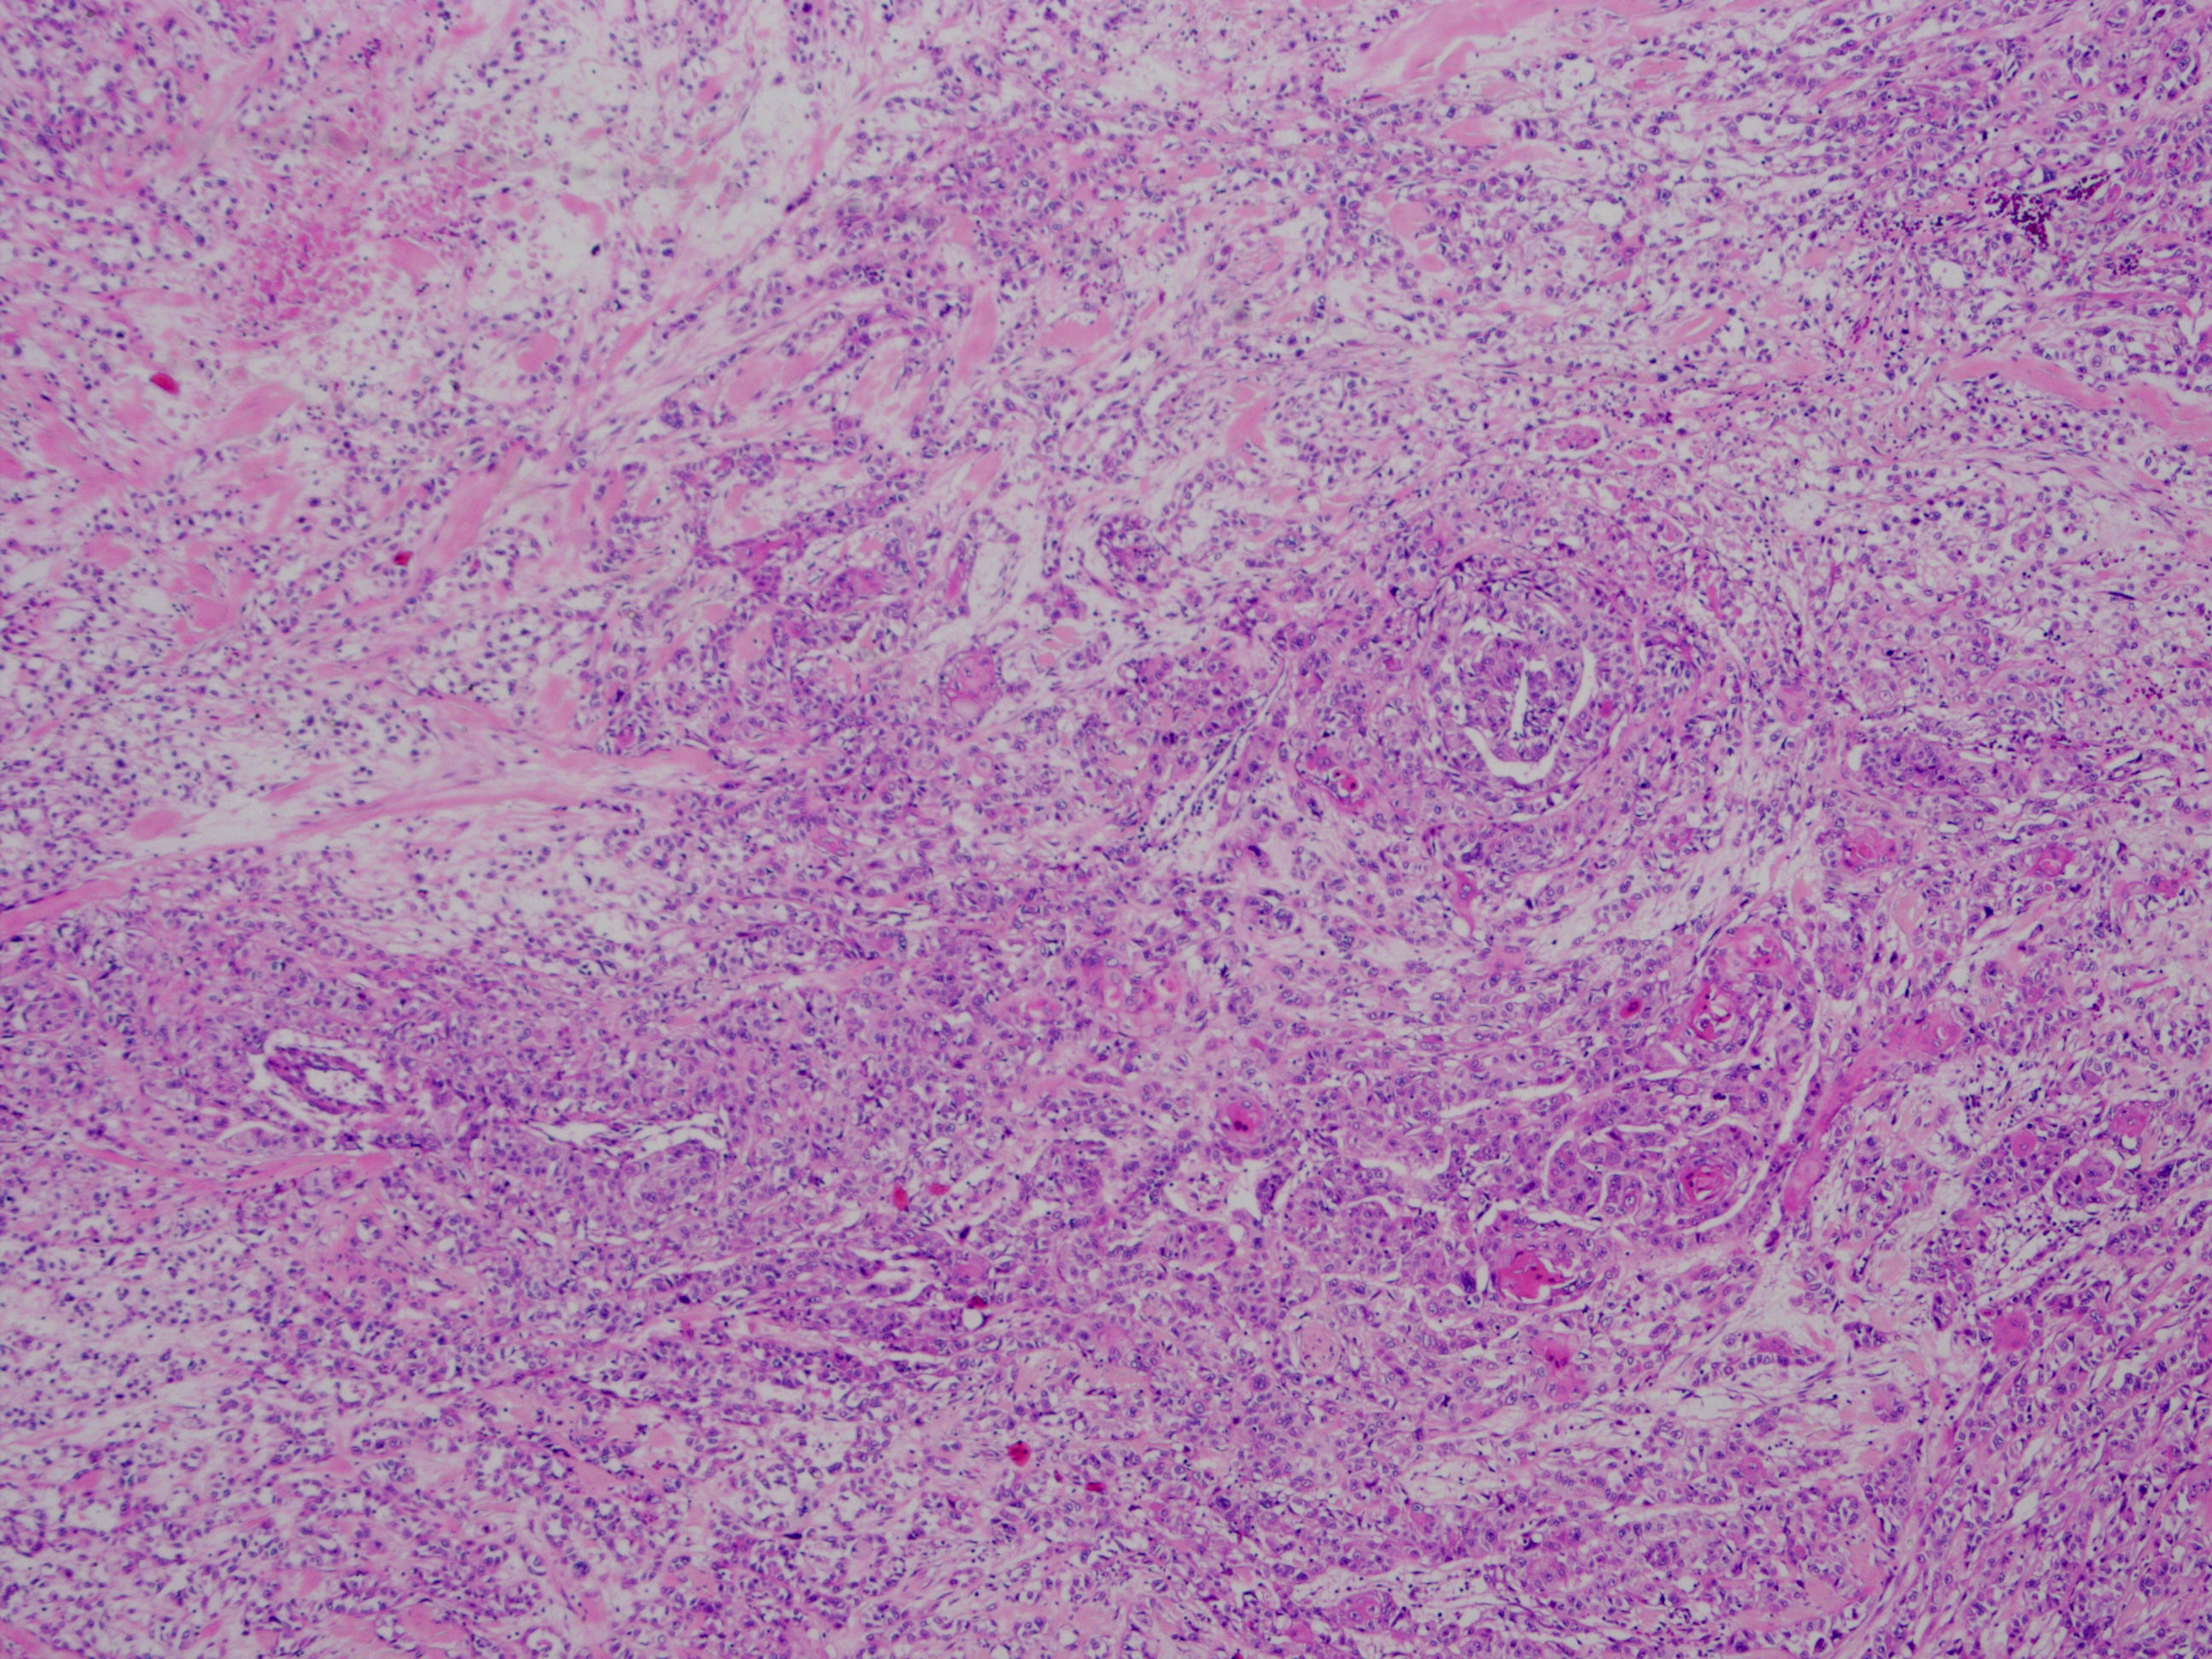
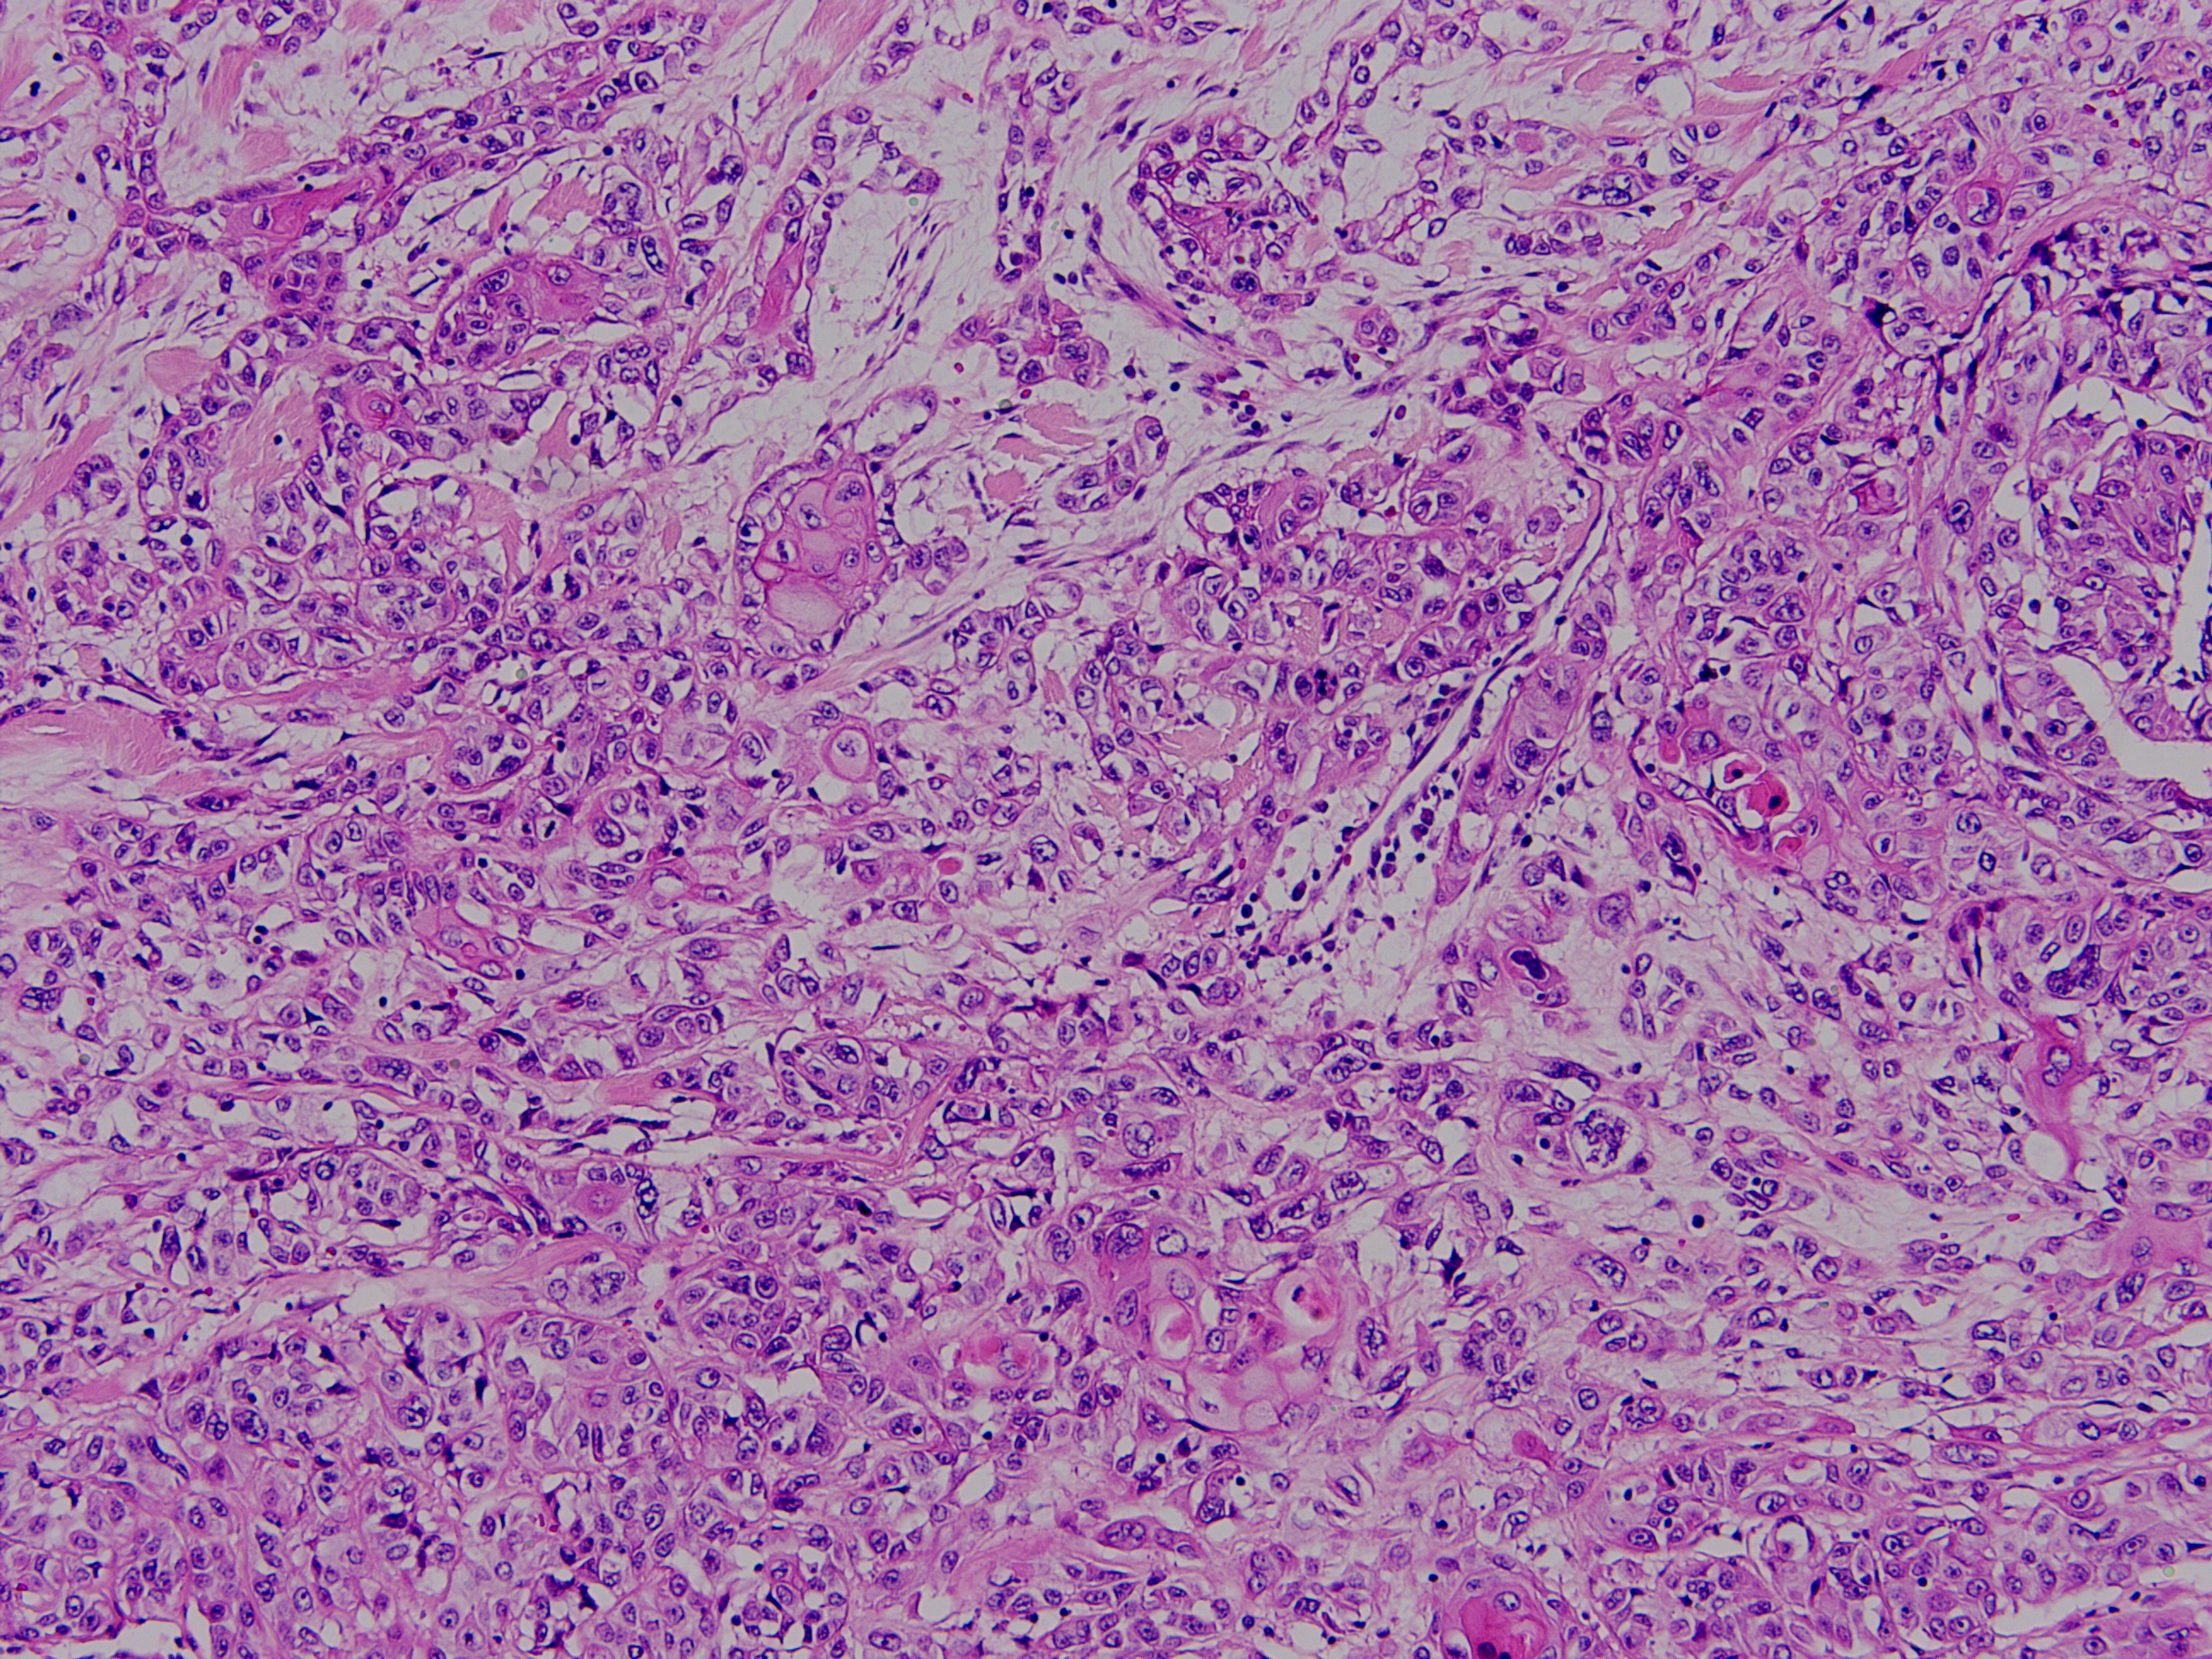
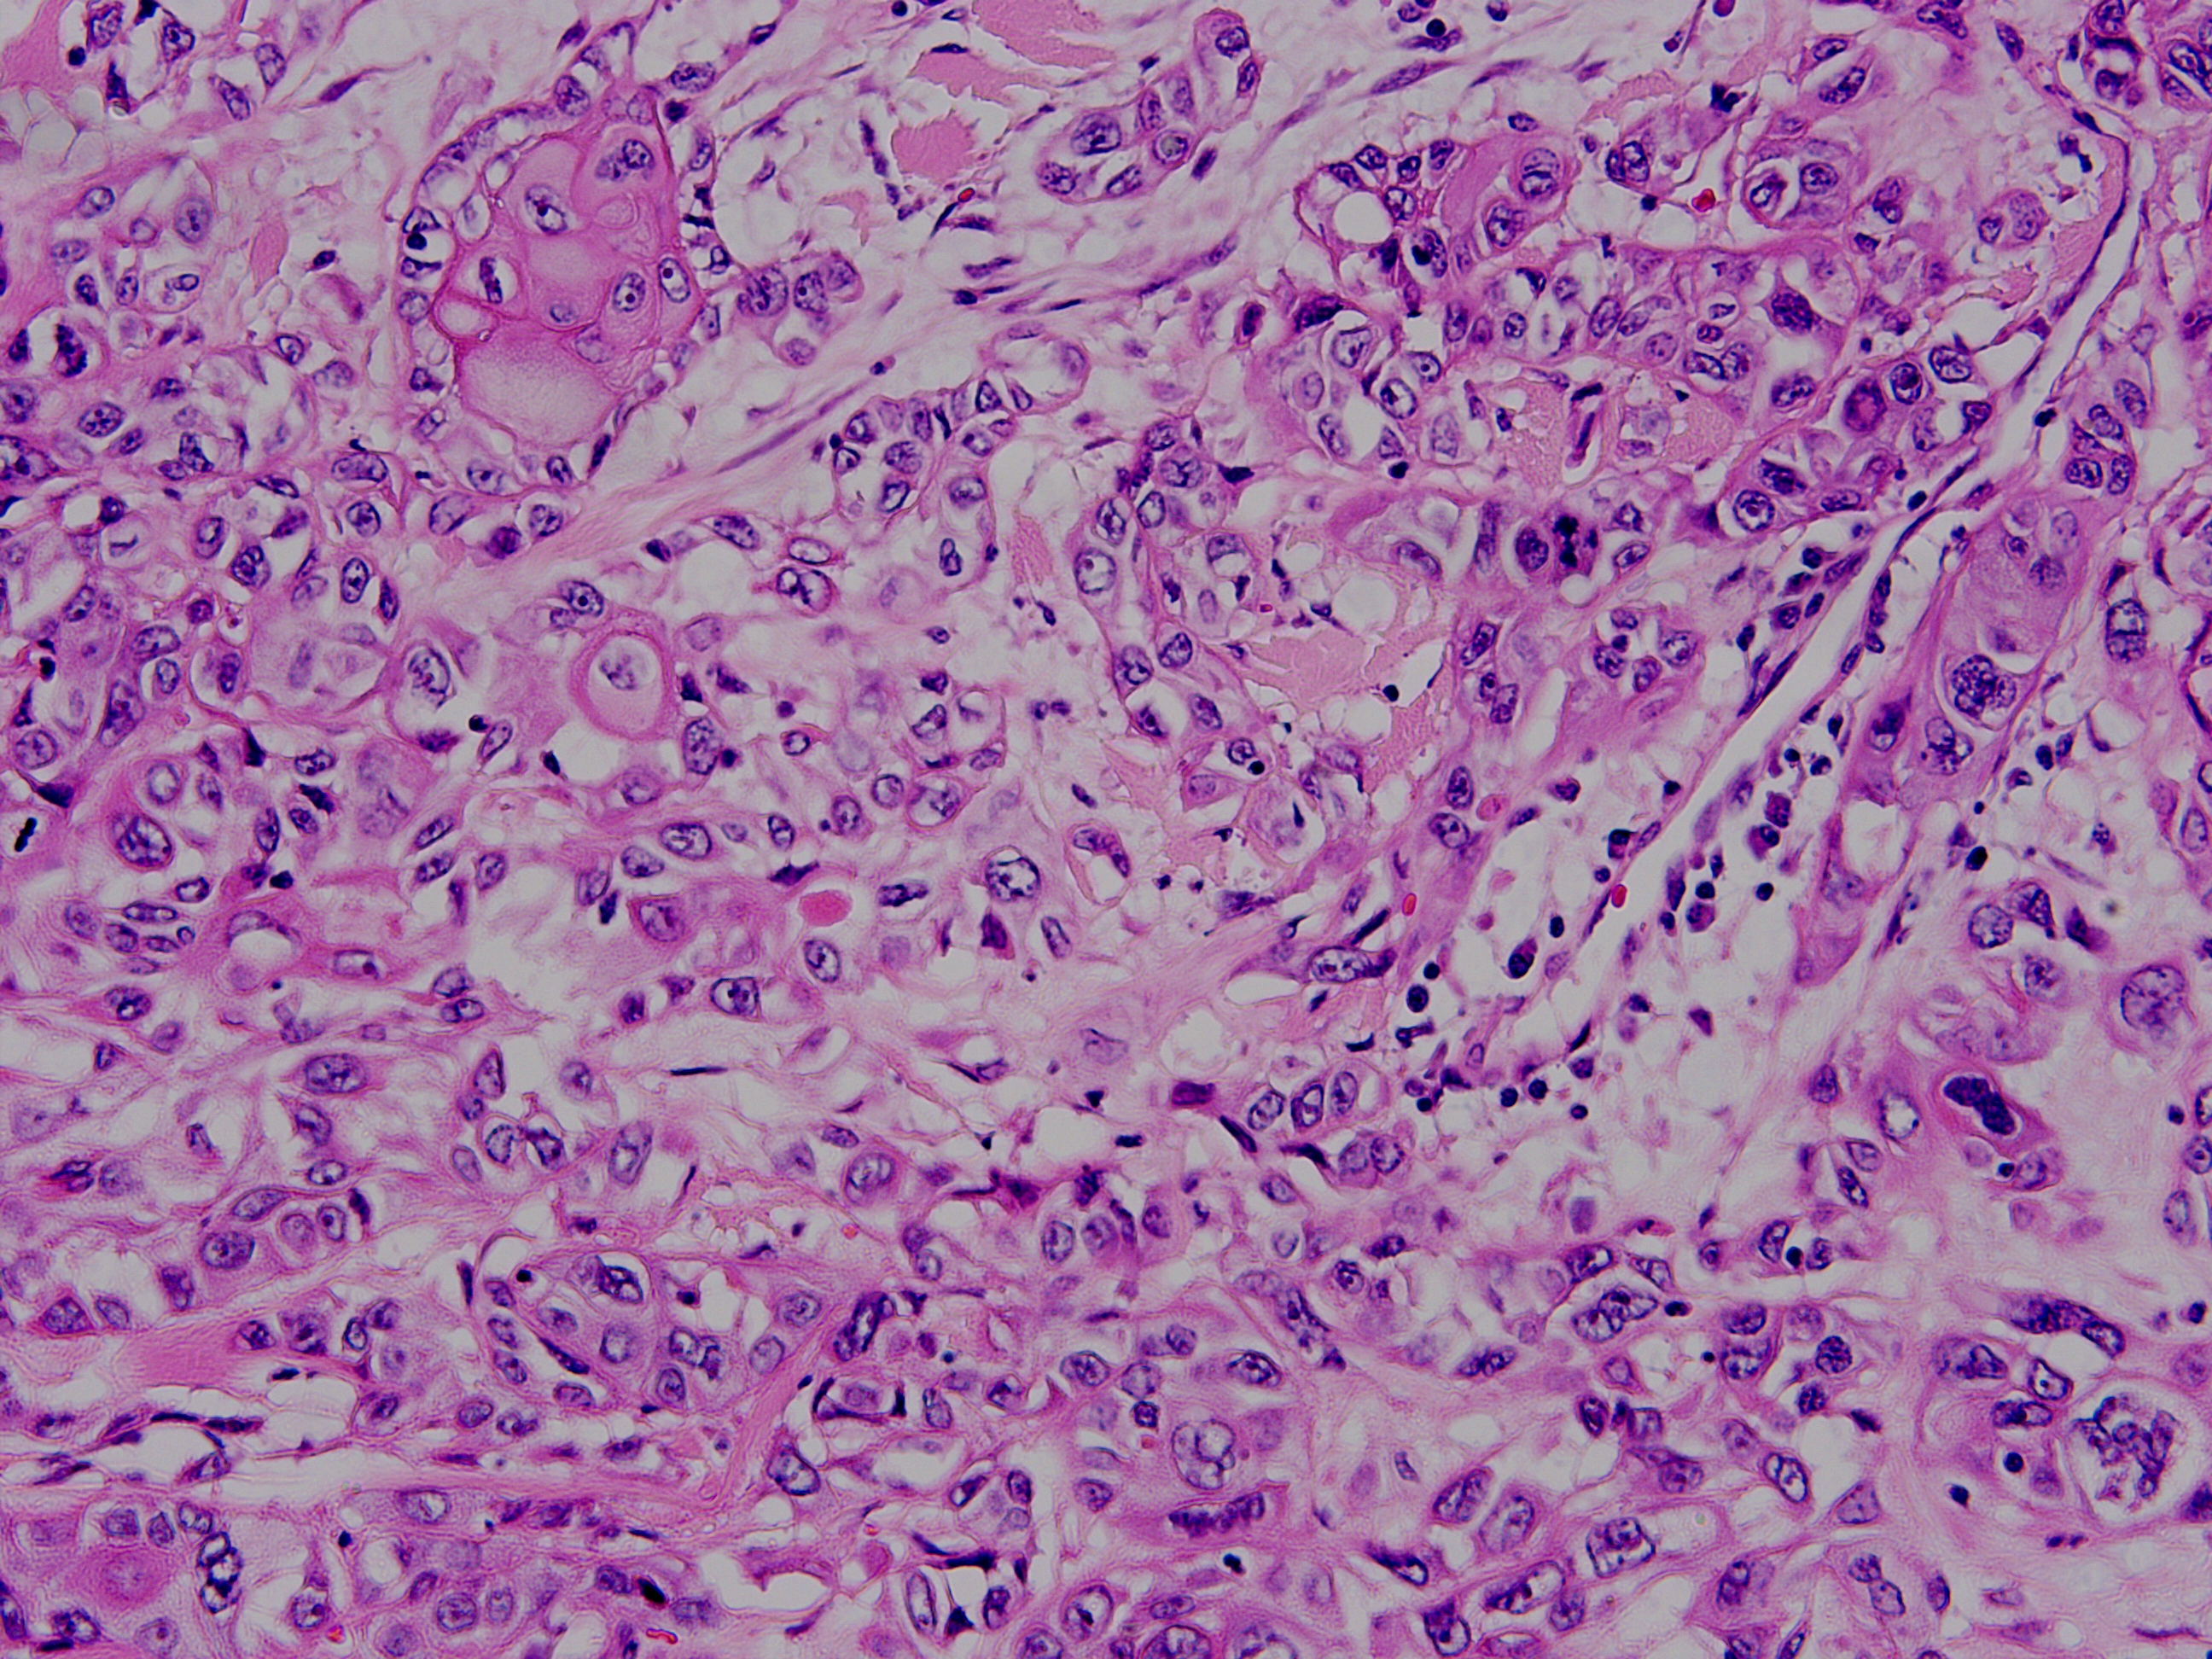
Hematoxylin and eosin section from the gingiva or jaw, with the tumor core photographed through the microscope with objectives of 4×, 10× and 20×, in that order.
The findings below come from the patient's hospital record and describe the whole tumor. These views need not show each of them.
The tumor was diagnosed as oral squamous cell carcinoma, poorly differentiated. The record notes vascular invasion and regional lymph node metastasis. No evidence of perineural invasion is recorded. The surgical margin was recorded as clear of tumor.